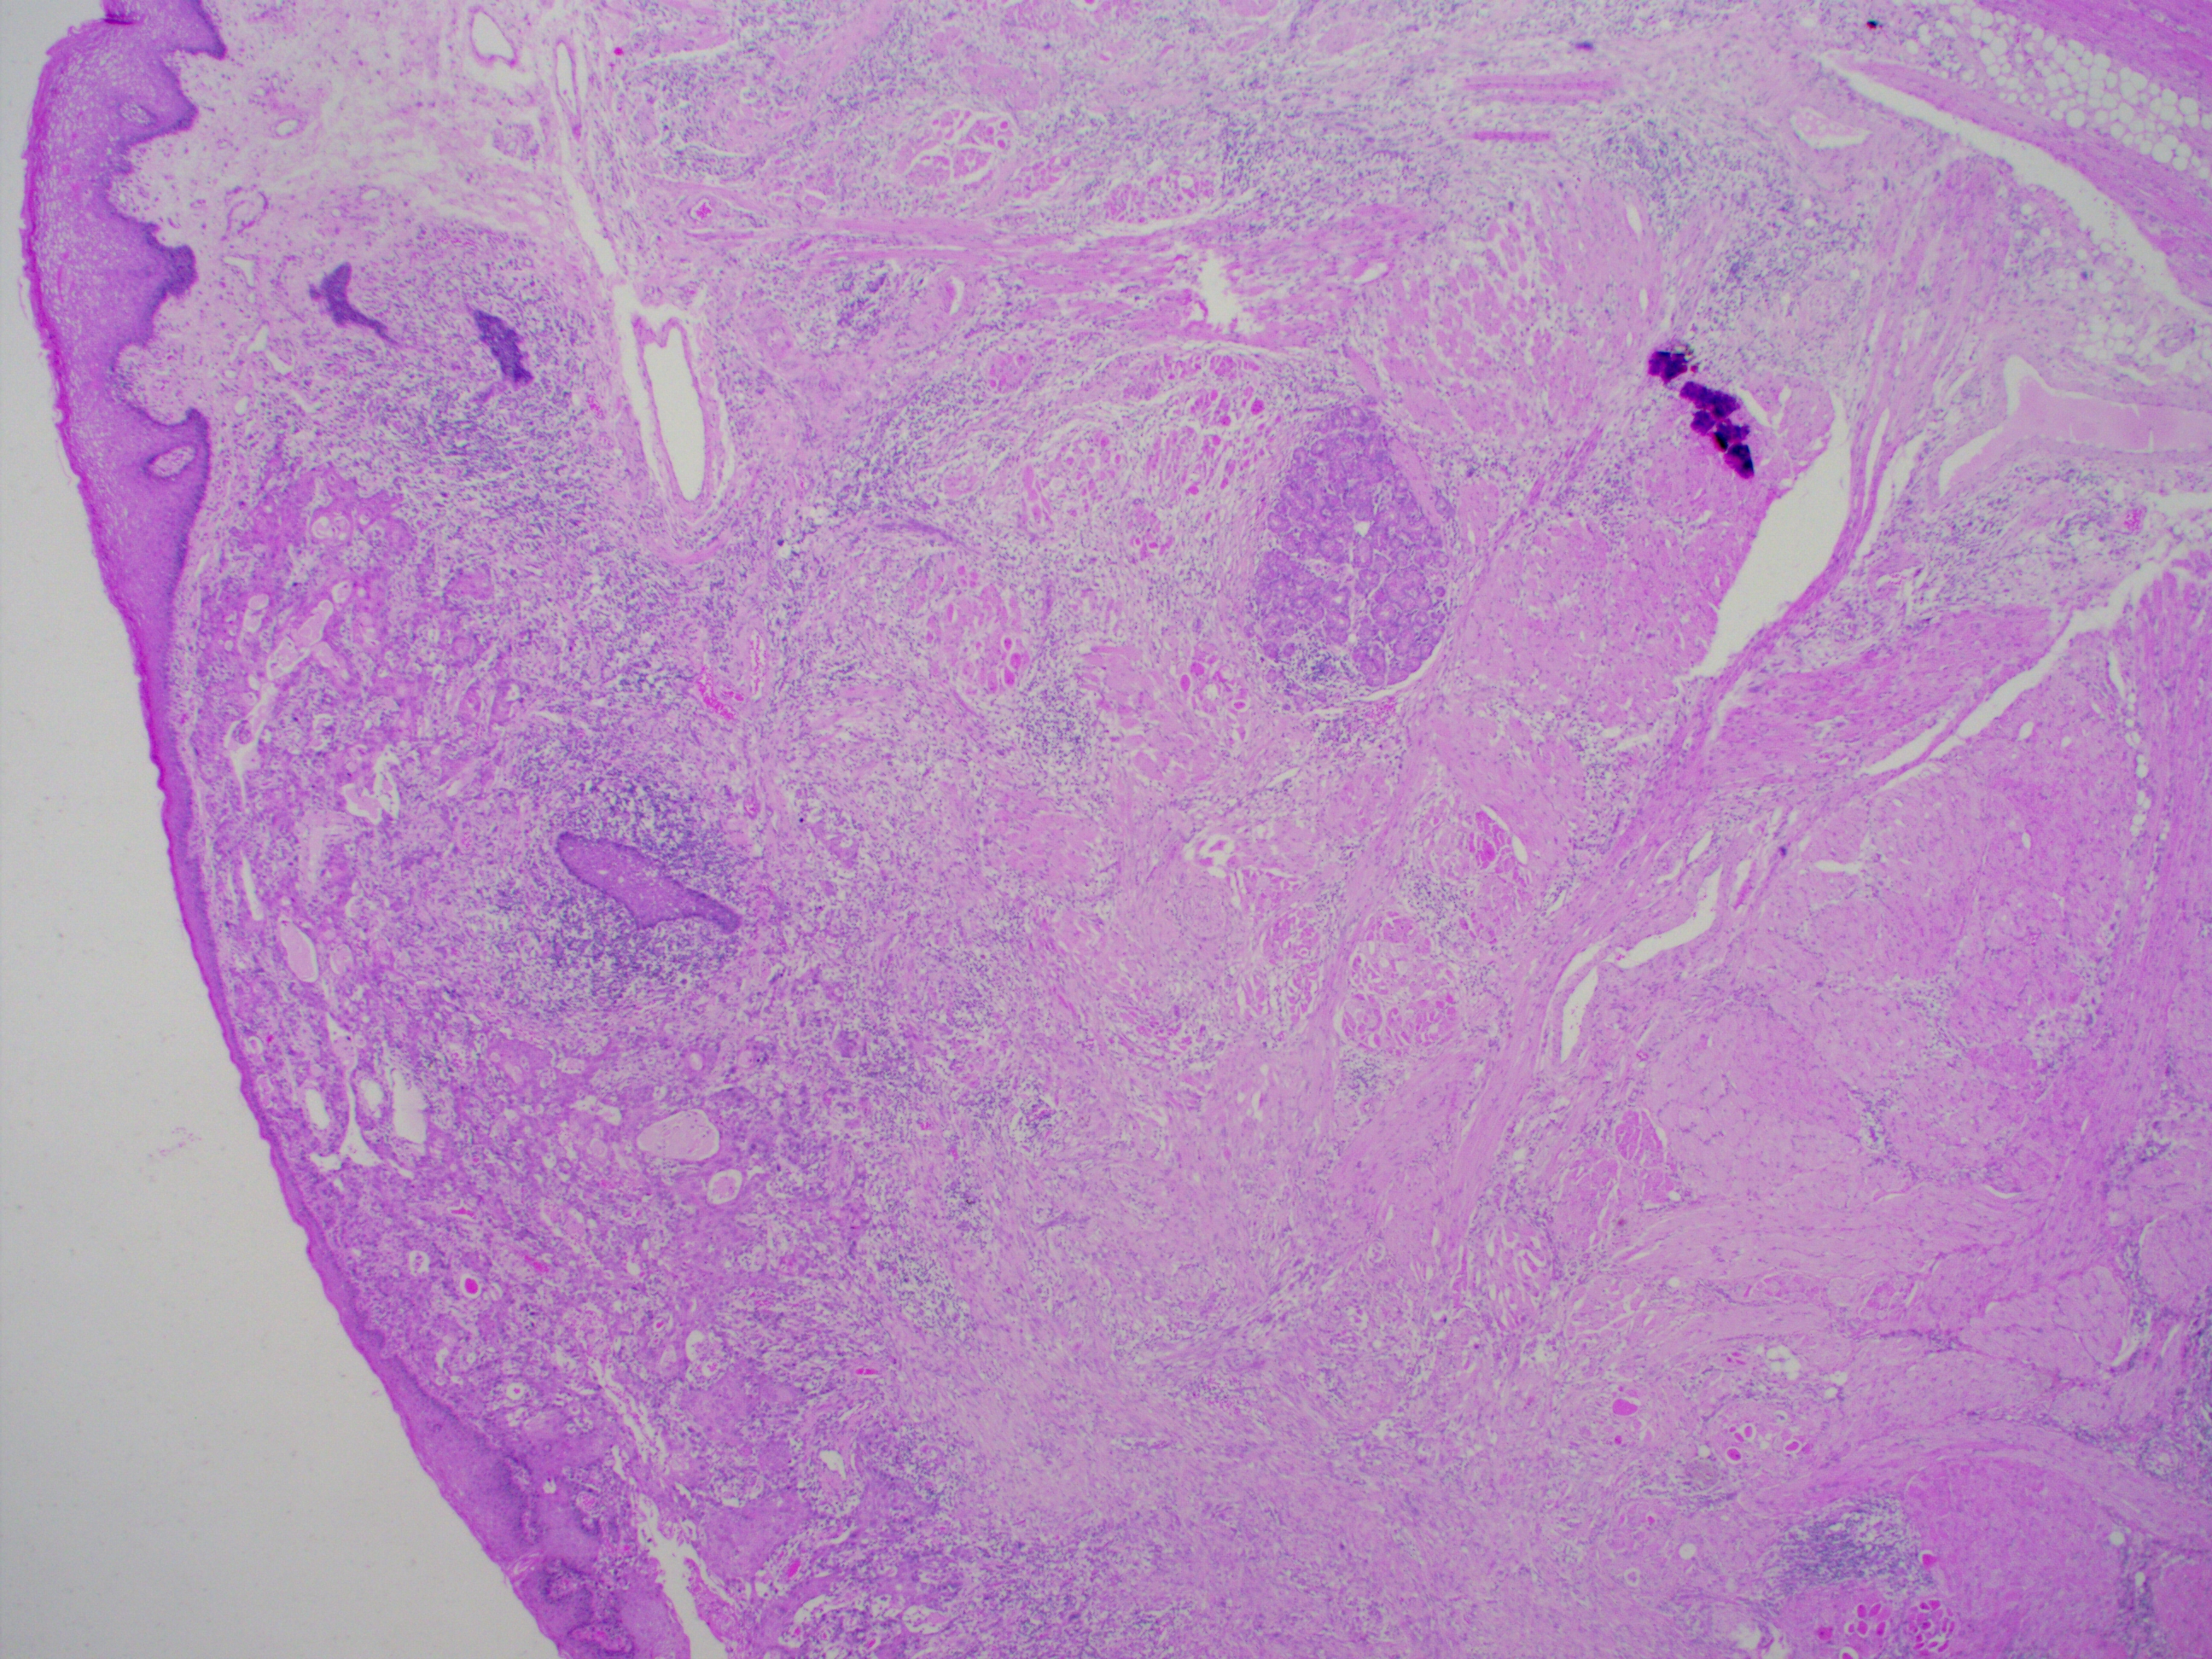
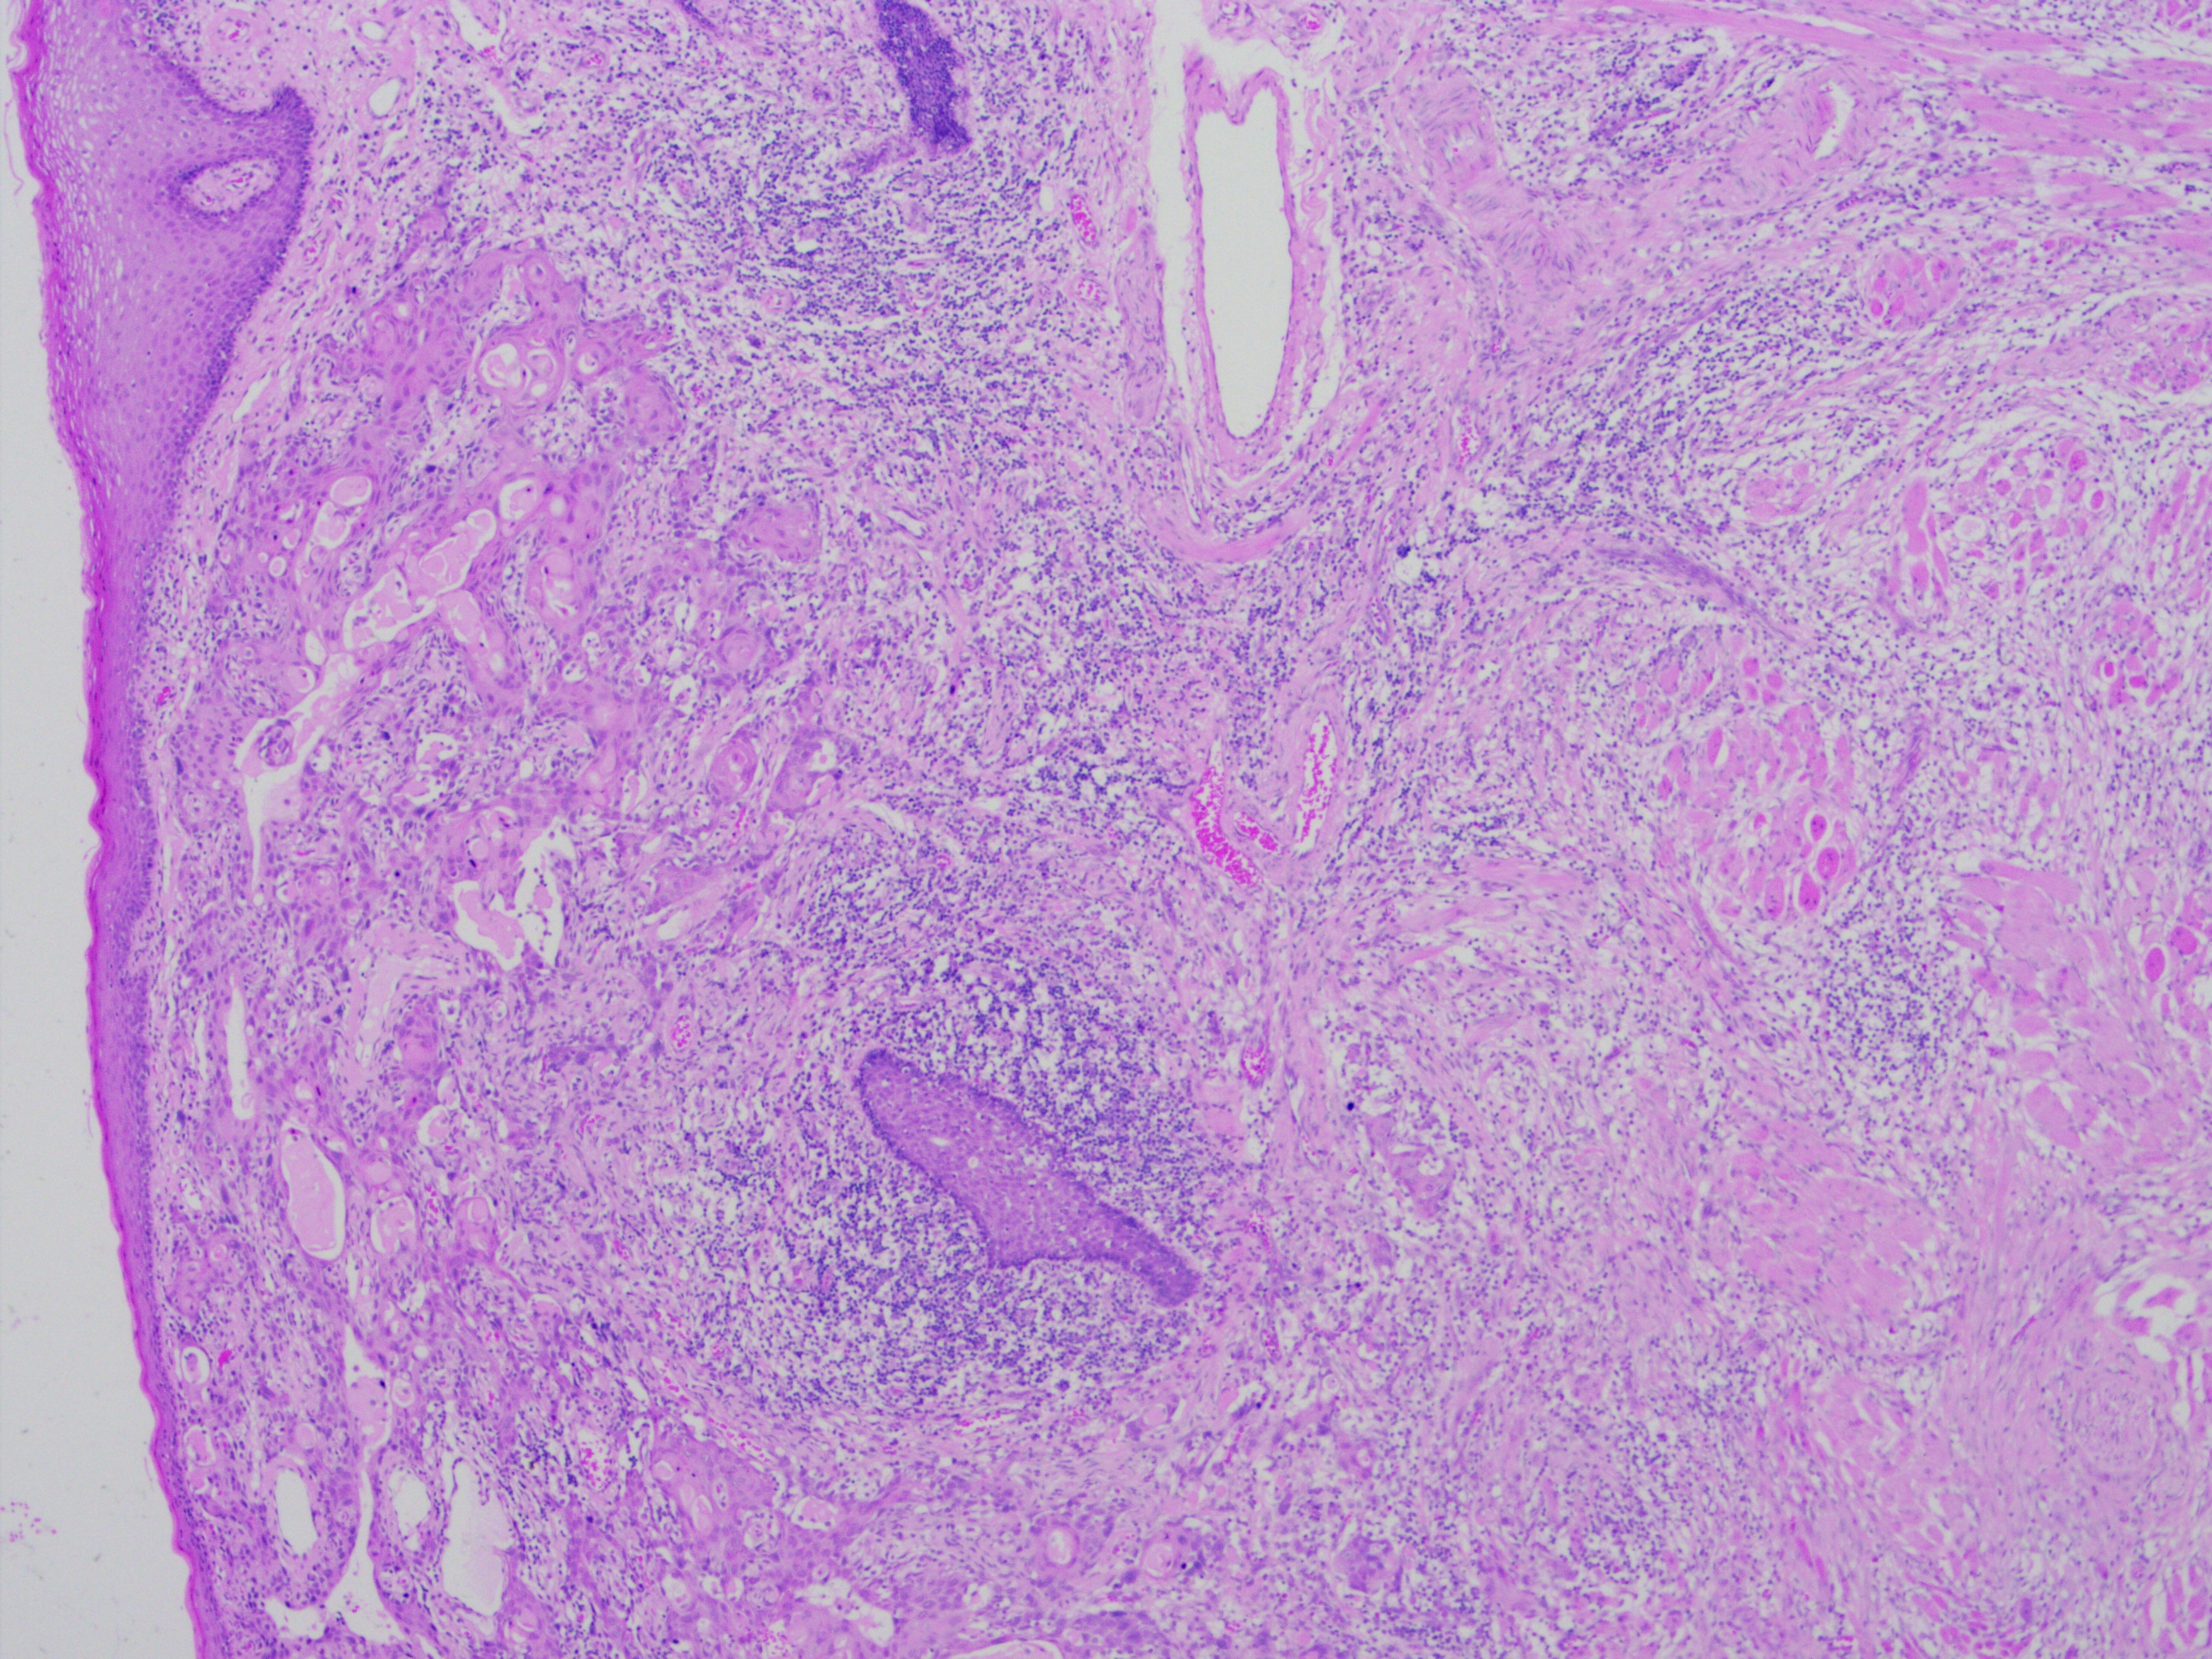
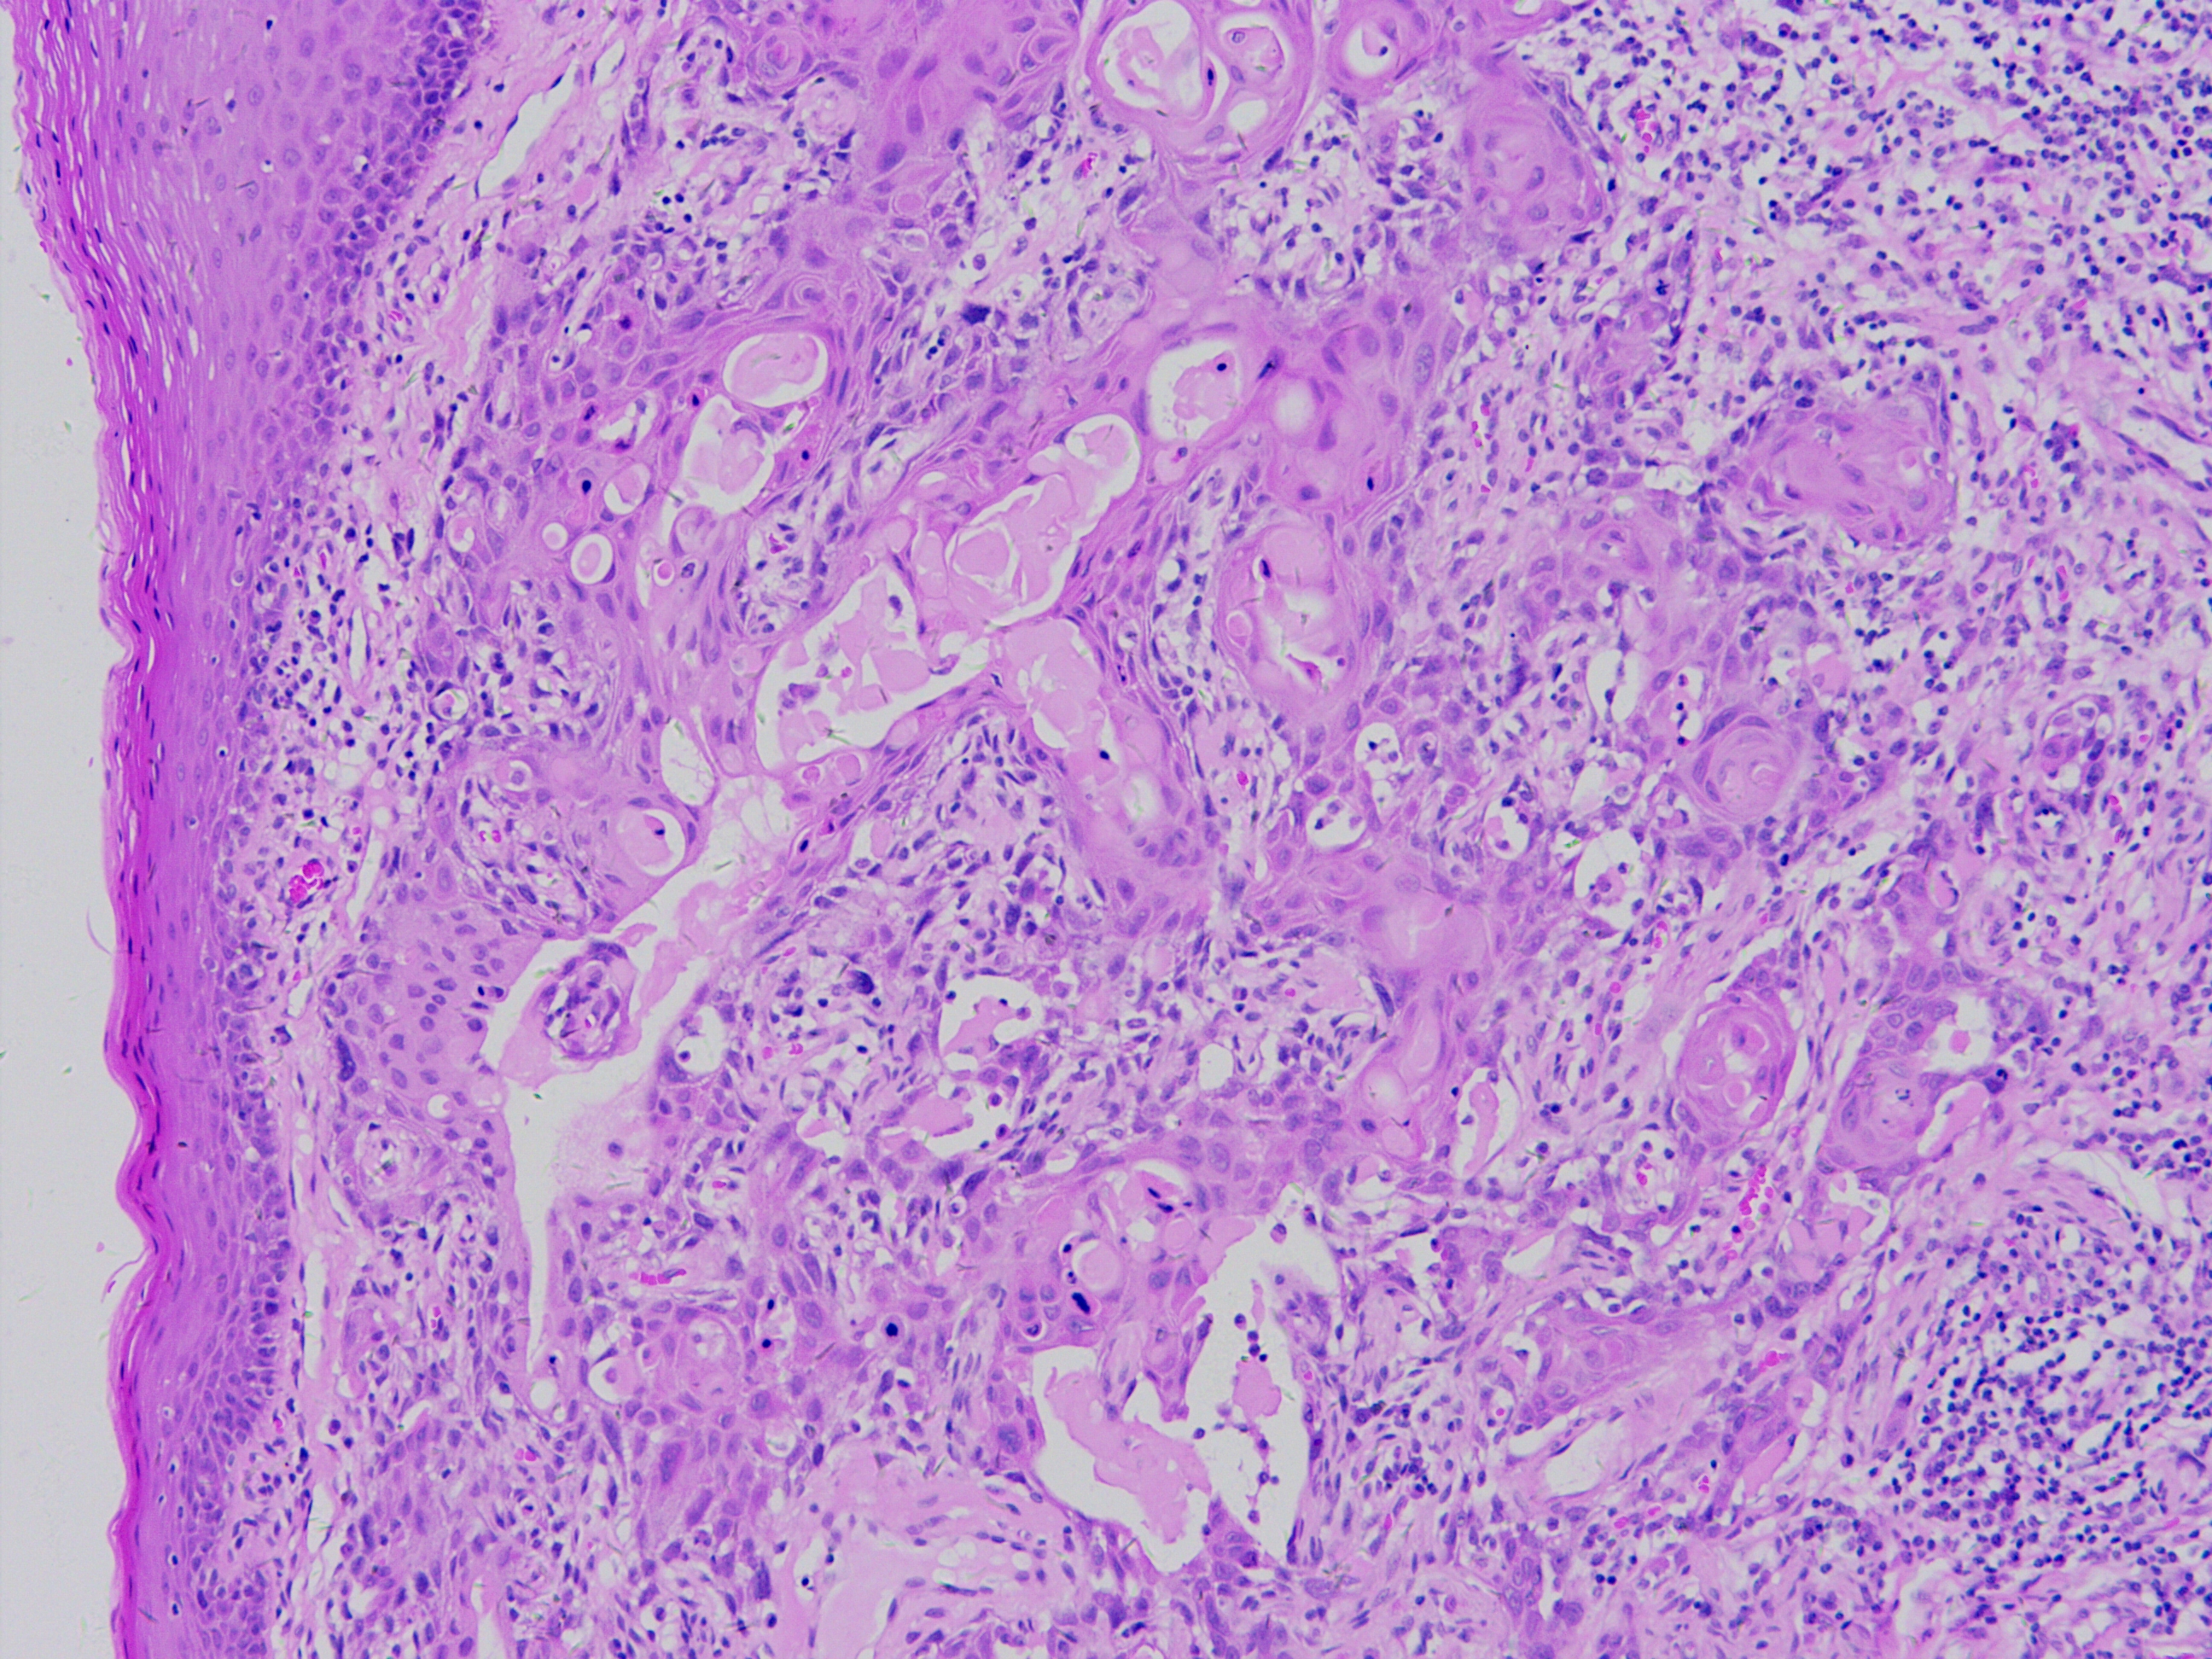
Histology of a lesion of the tongue (H&E). The pathologist photographed the tumor at ×20, ×40 and ×100, in that order.
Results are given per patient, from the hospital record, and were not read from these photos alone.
The diagnosis is moderately differentiated squamous cell carcinoma of the tongue. Recorded findings include intravascular tumor emboli. No evidence of perineural invasion (PNI) or metastasis to head and neck lymph nodes is recorded. The surgical margin was clear of tumor.